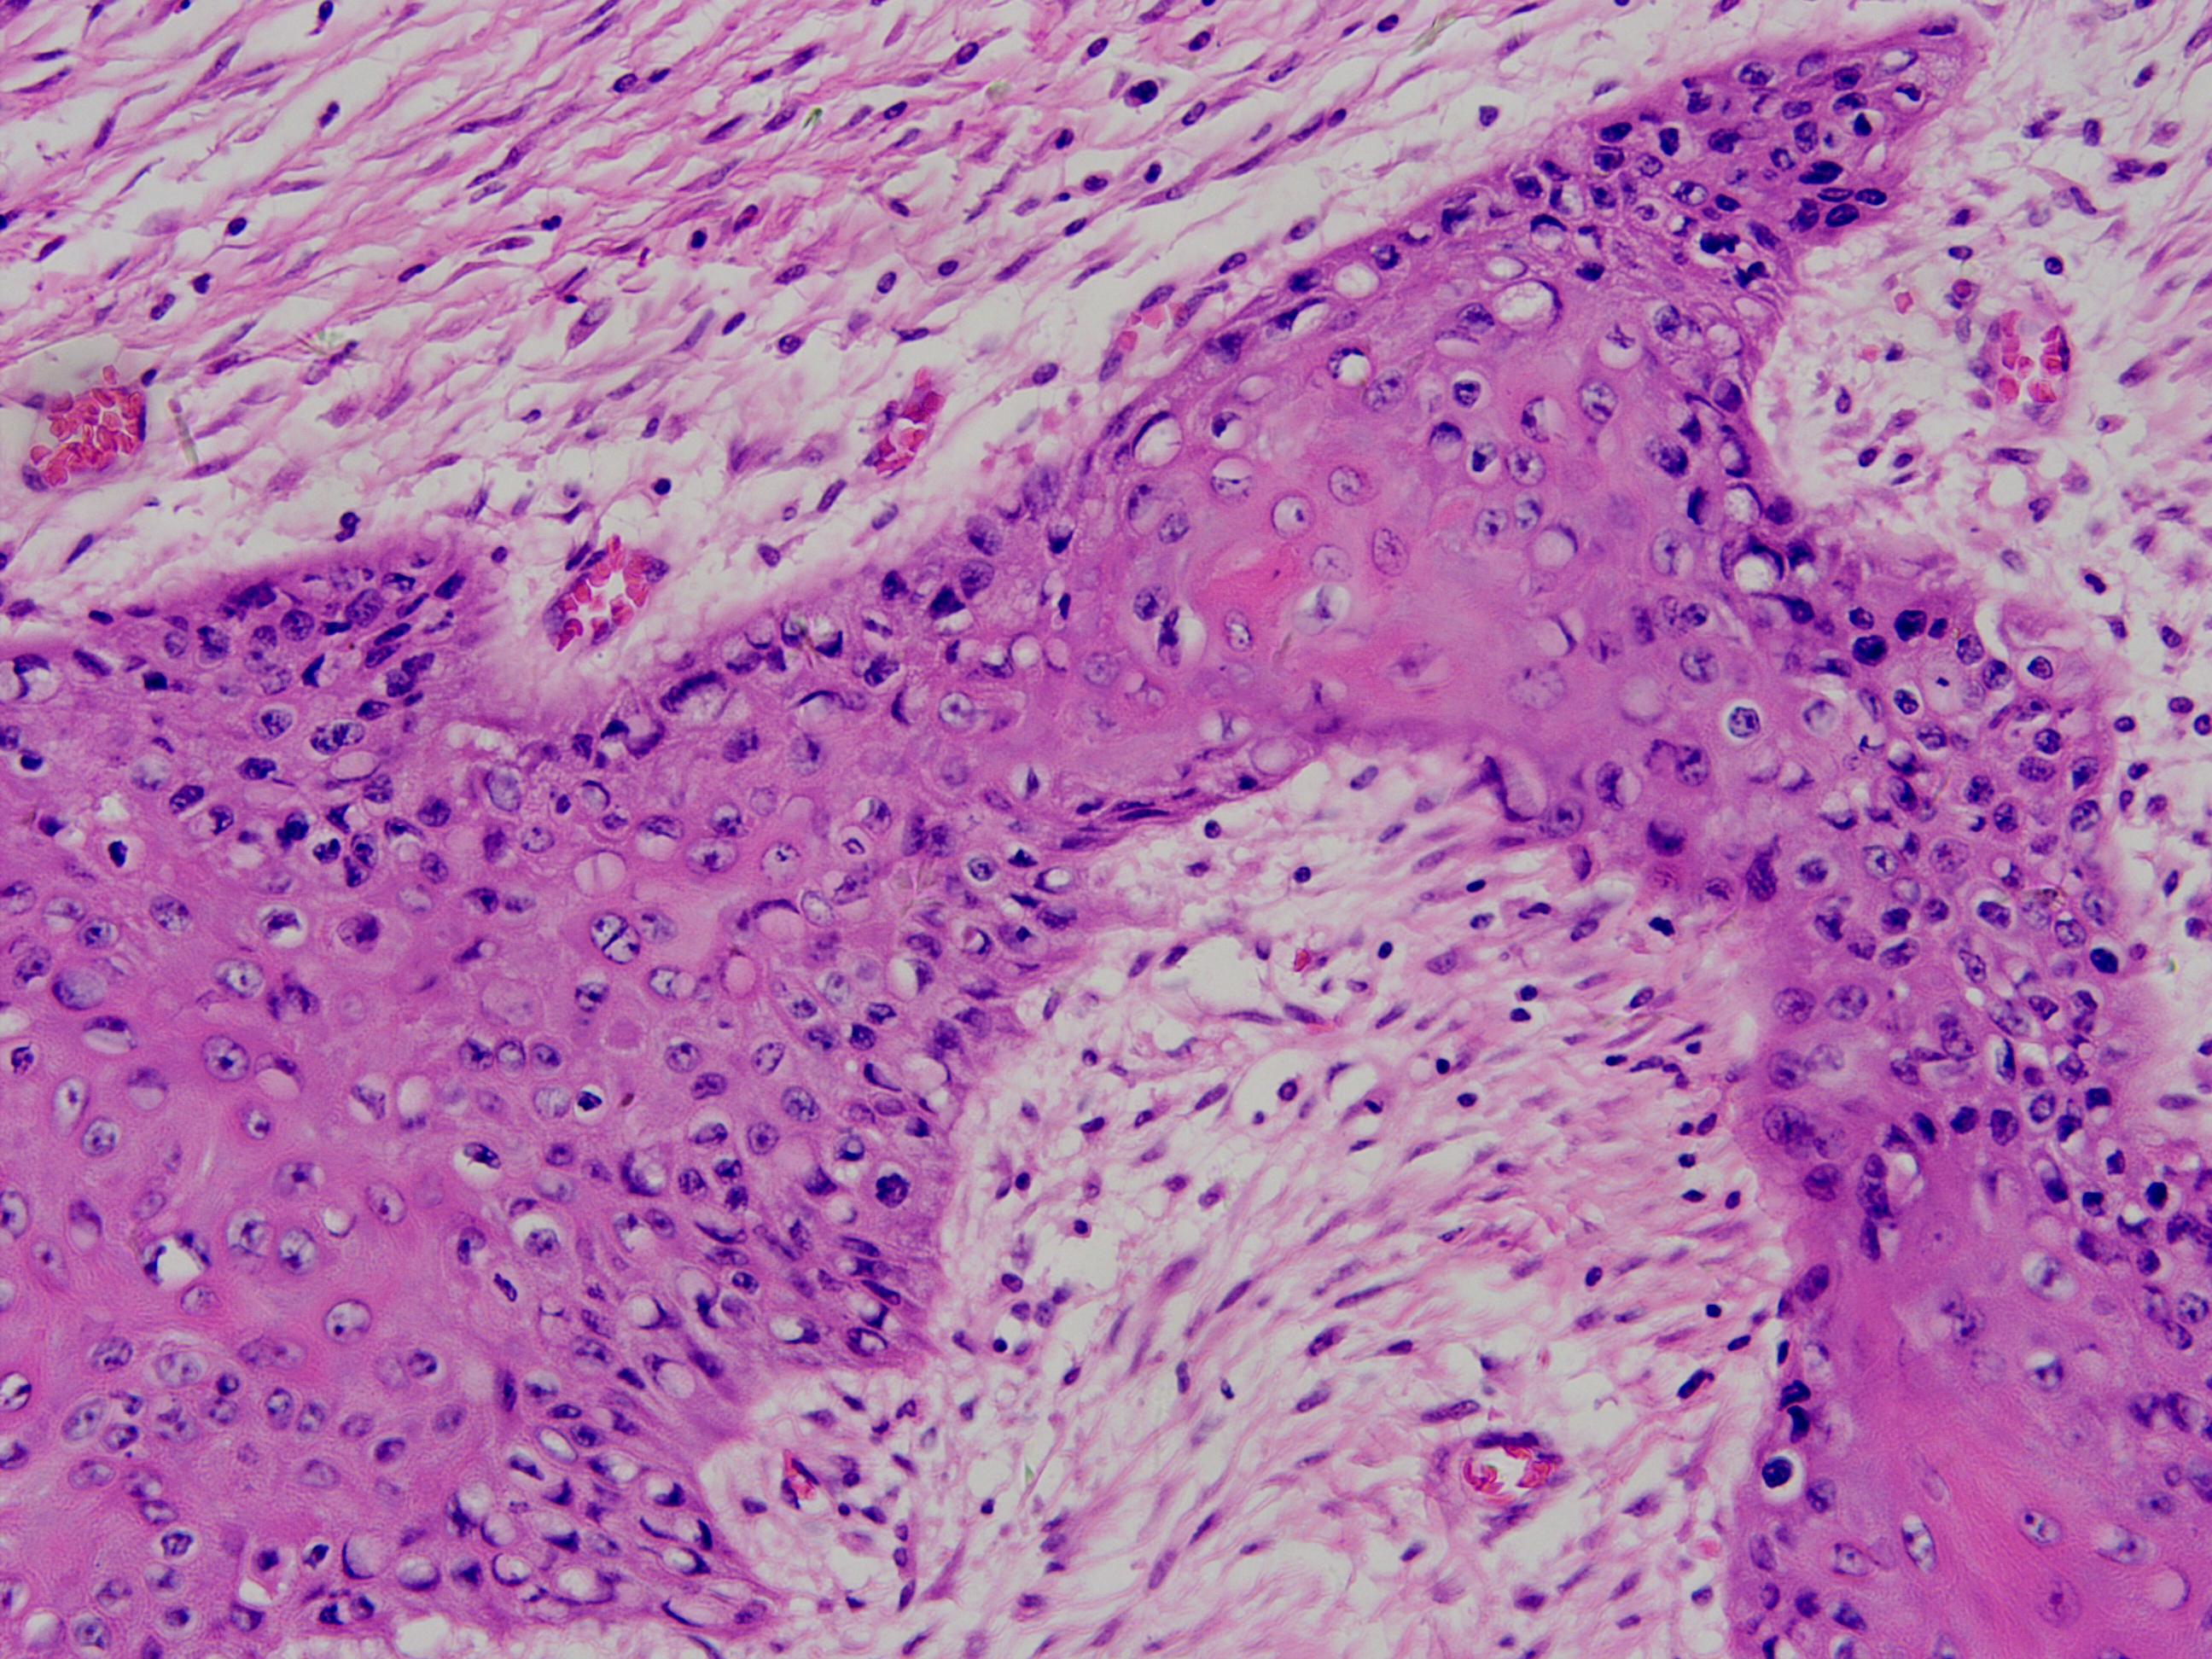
View 1: 20× objective.
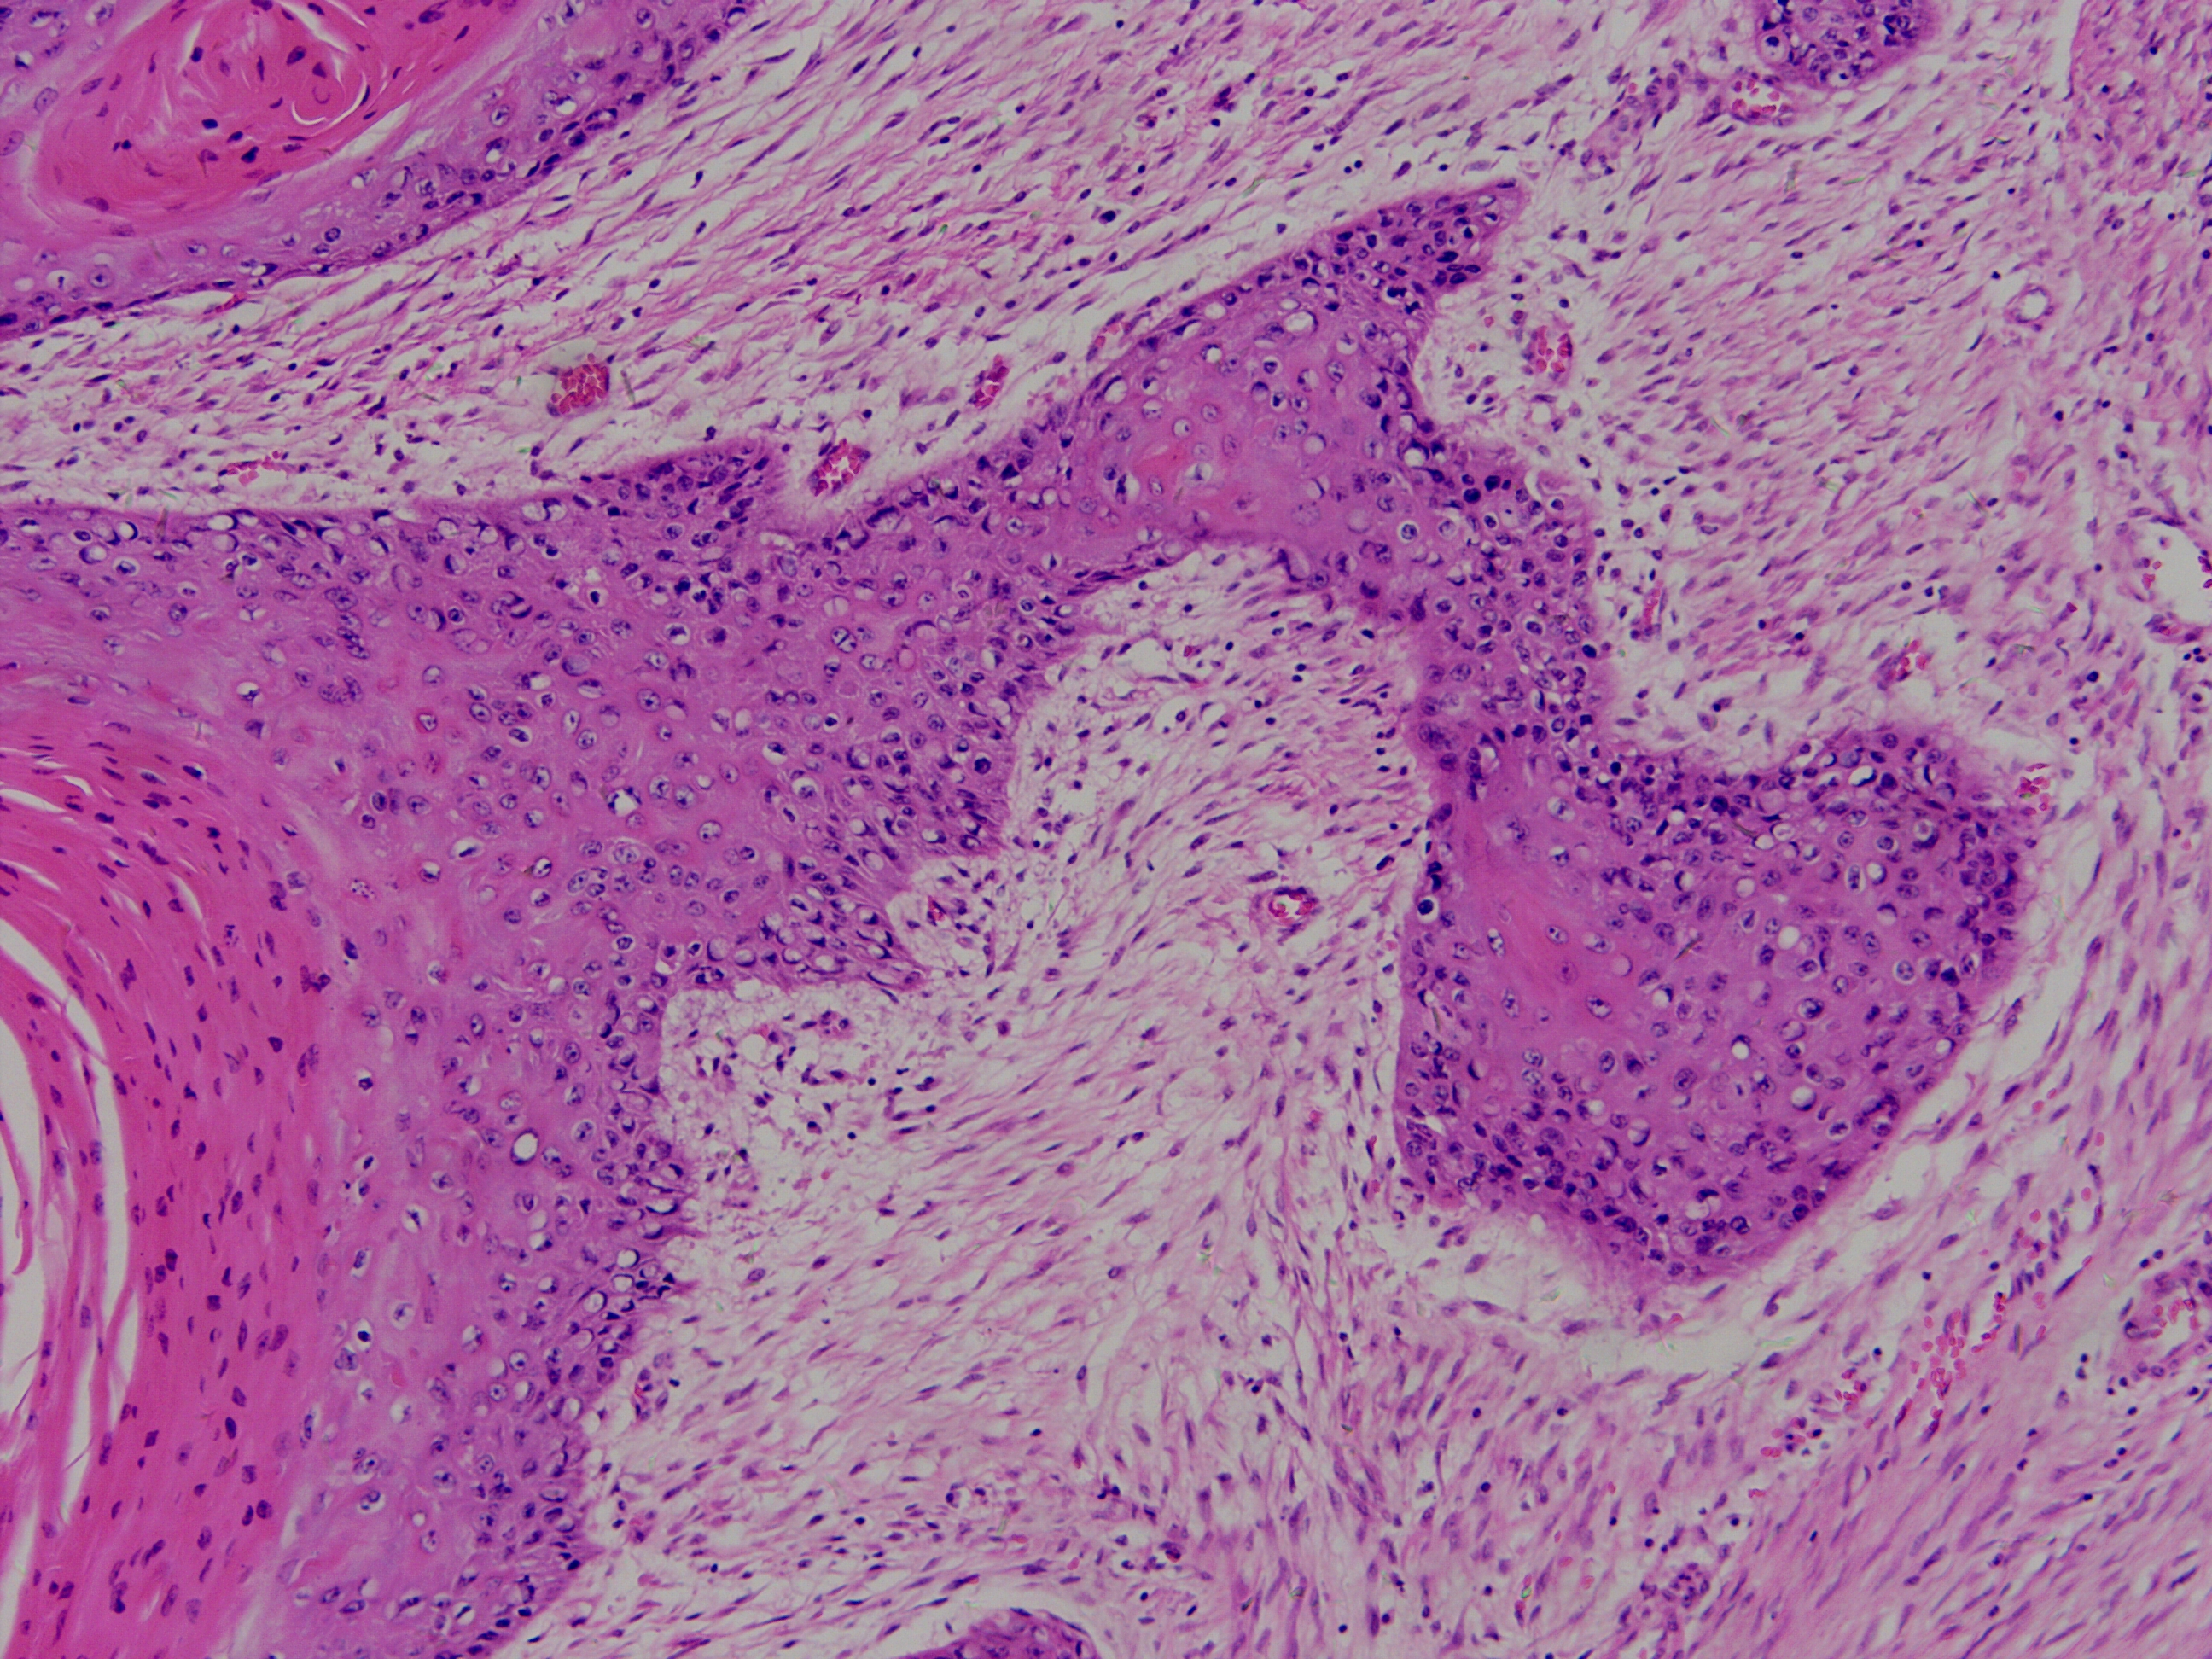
View 2: 10× objective.
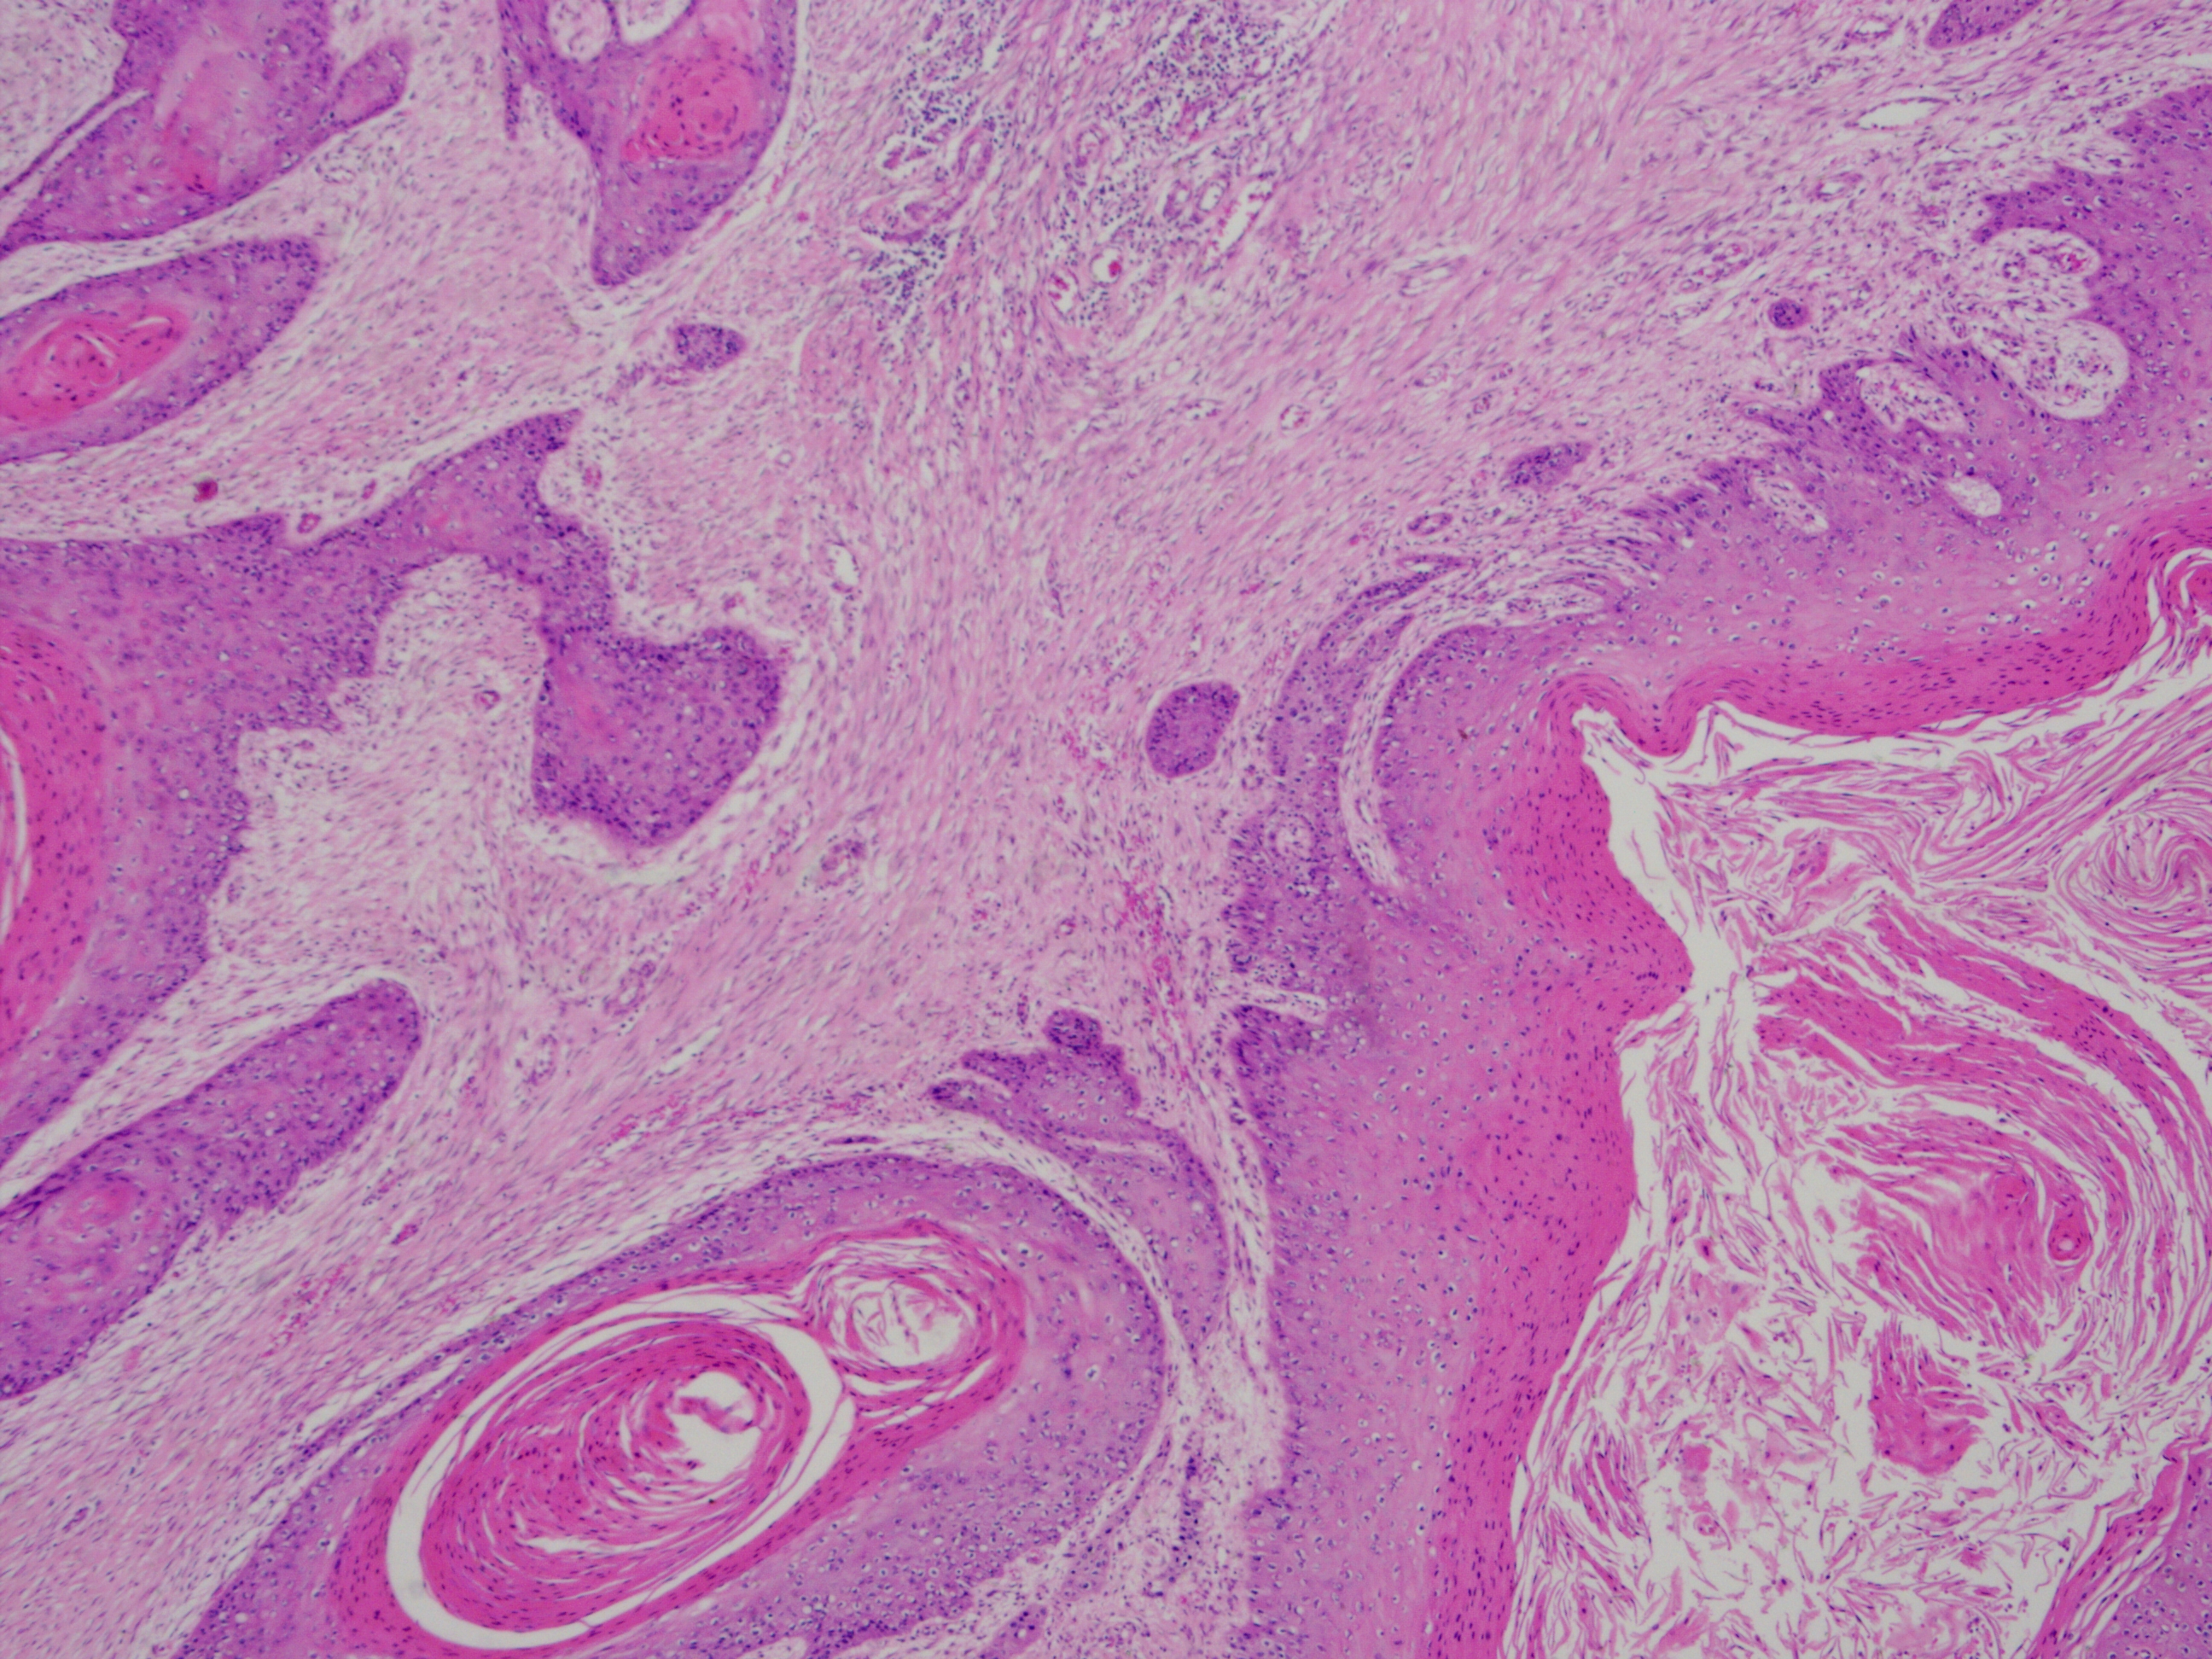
View 3: 4× objective.
Paraffin section from the tongue, H&E: three views of one area from the tumor.
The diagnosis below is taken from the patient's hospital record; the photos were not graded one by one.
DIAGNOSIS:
Well differentiated squamous cell carcinoma (G1).